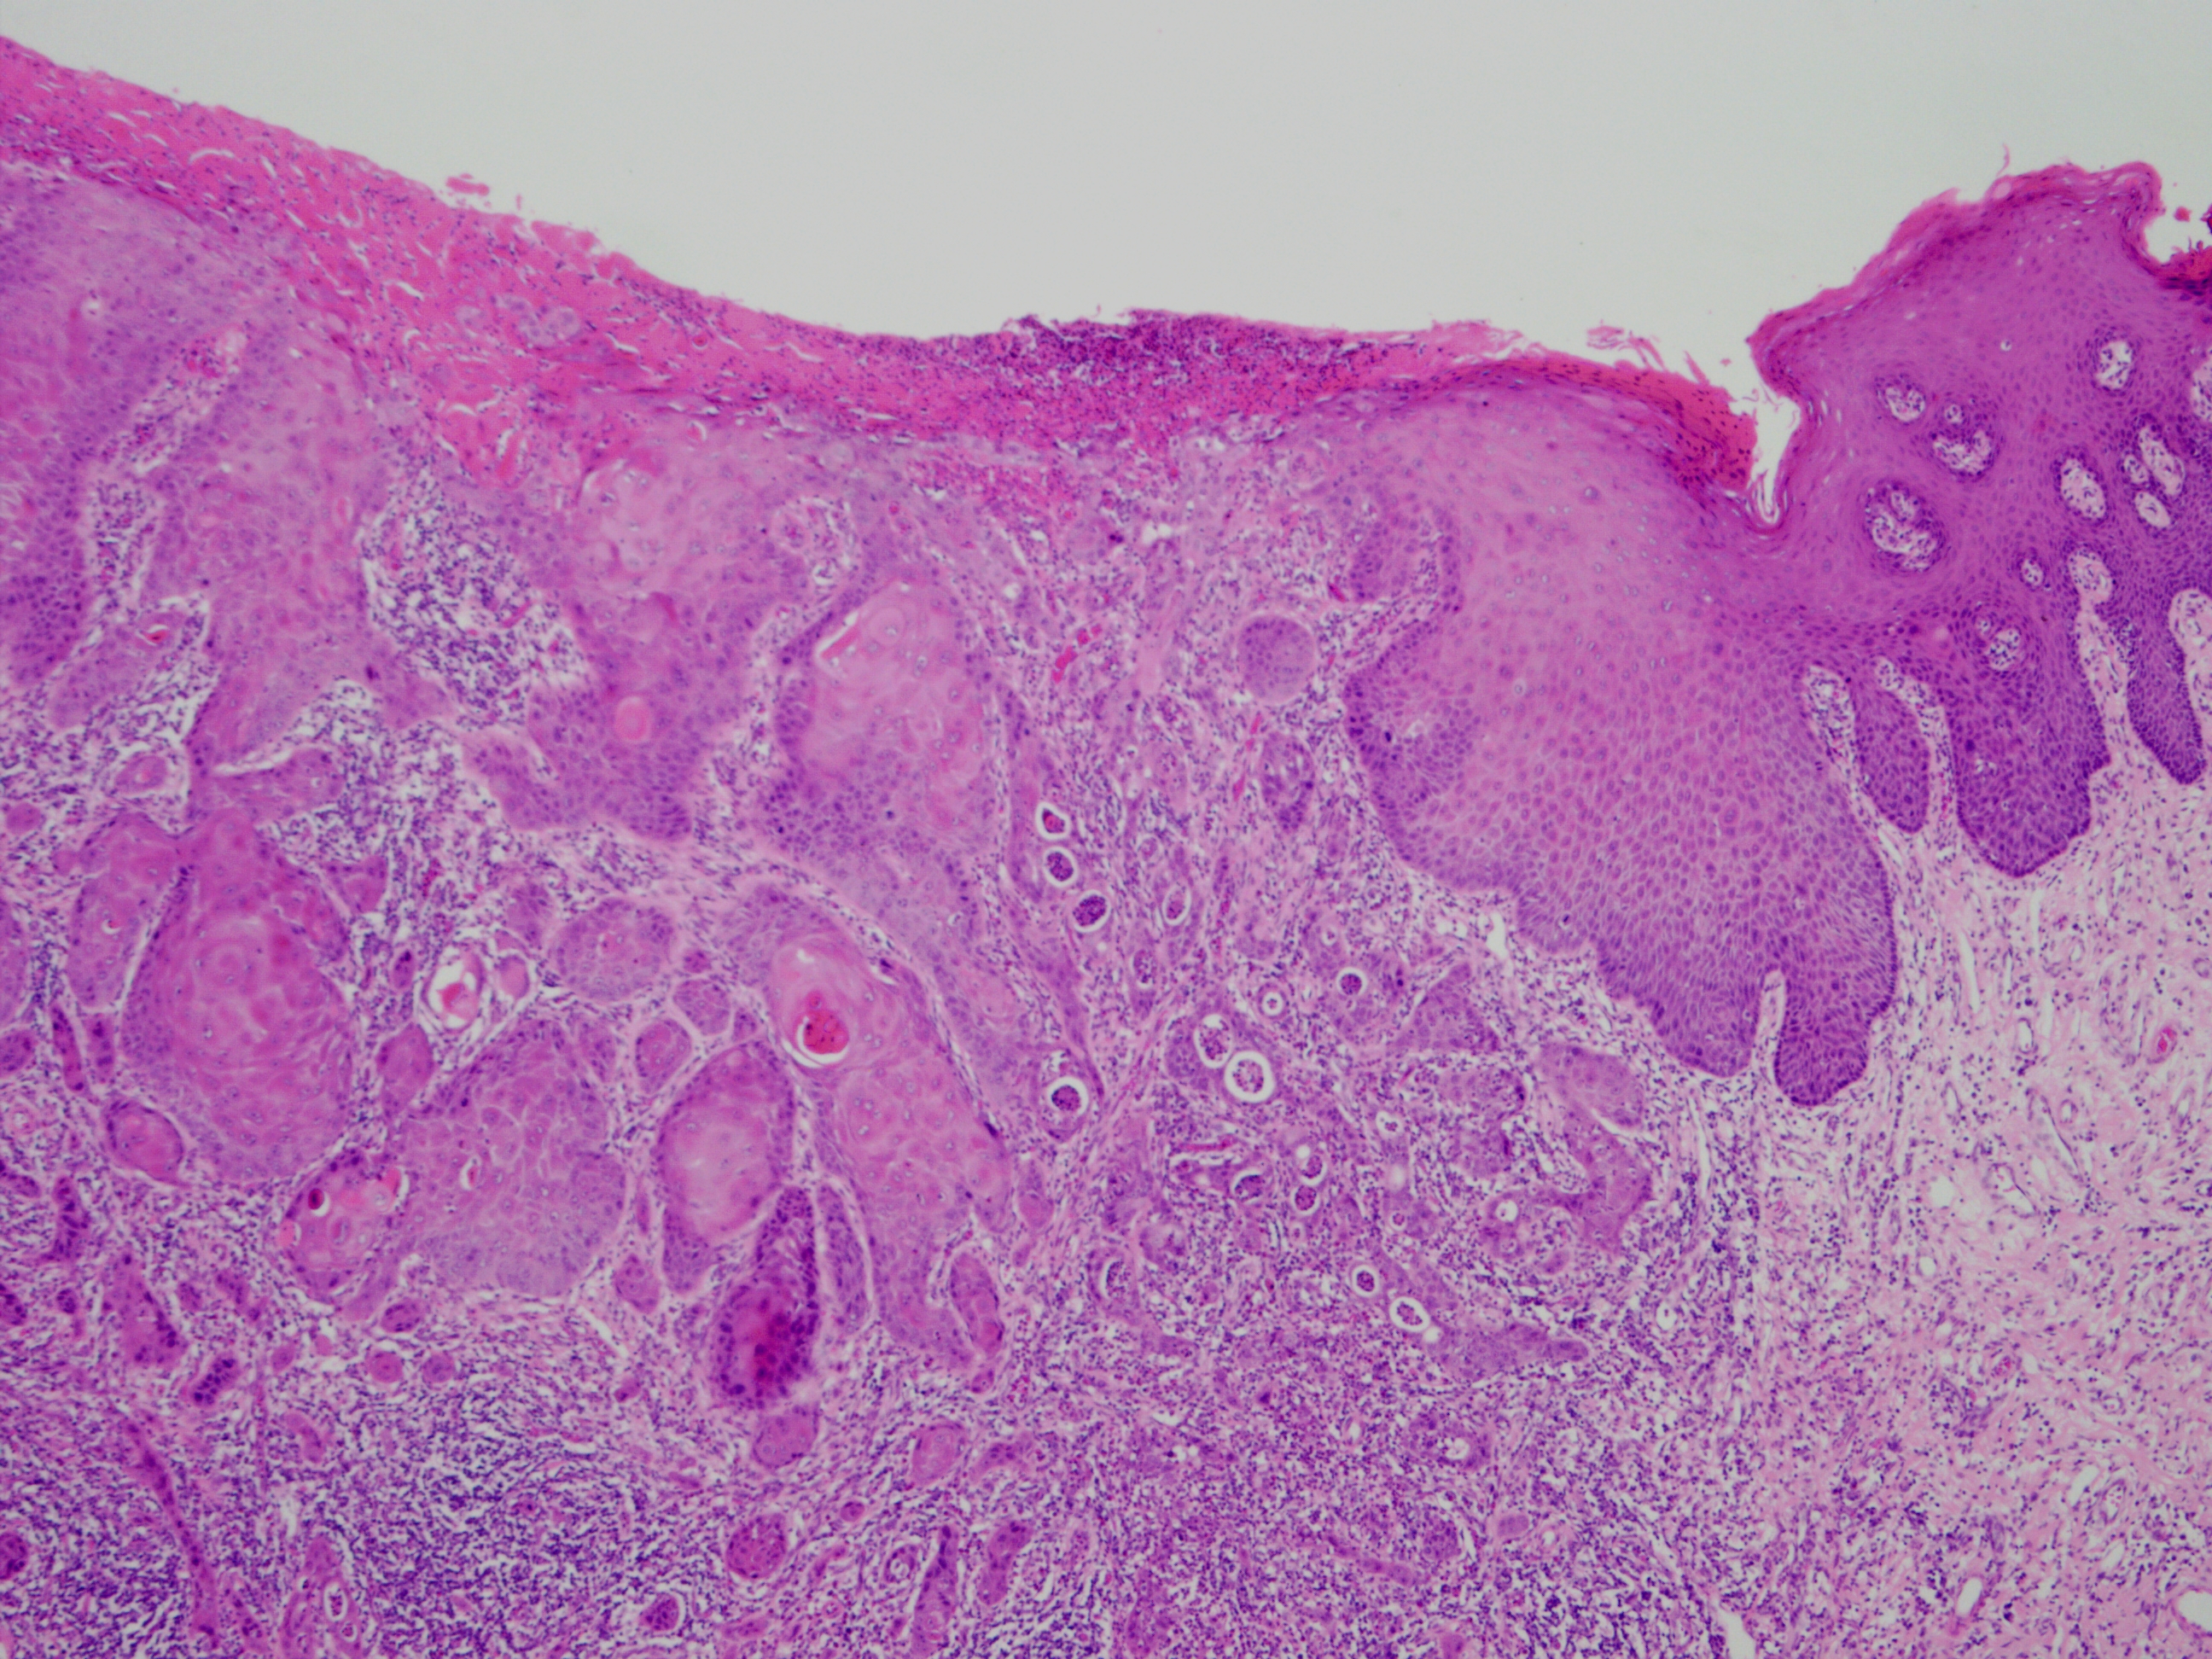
Figure 1. H&E, 4× objective.
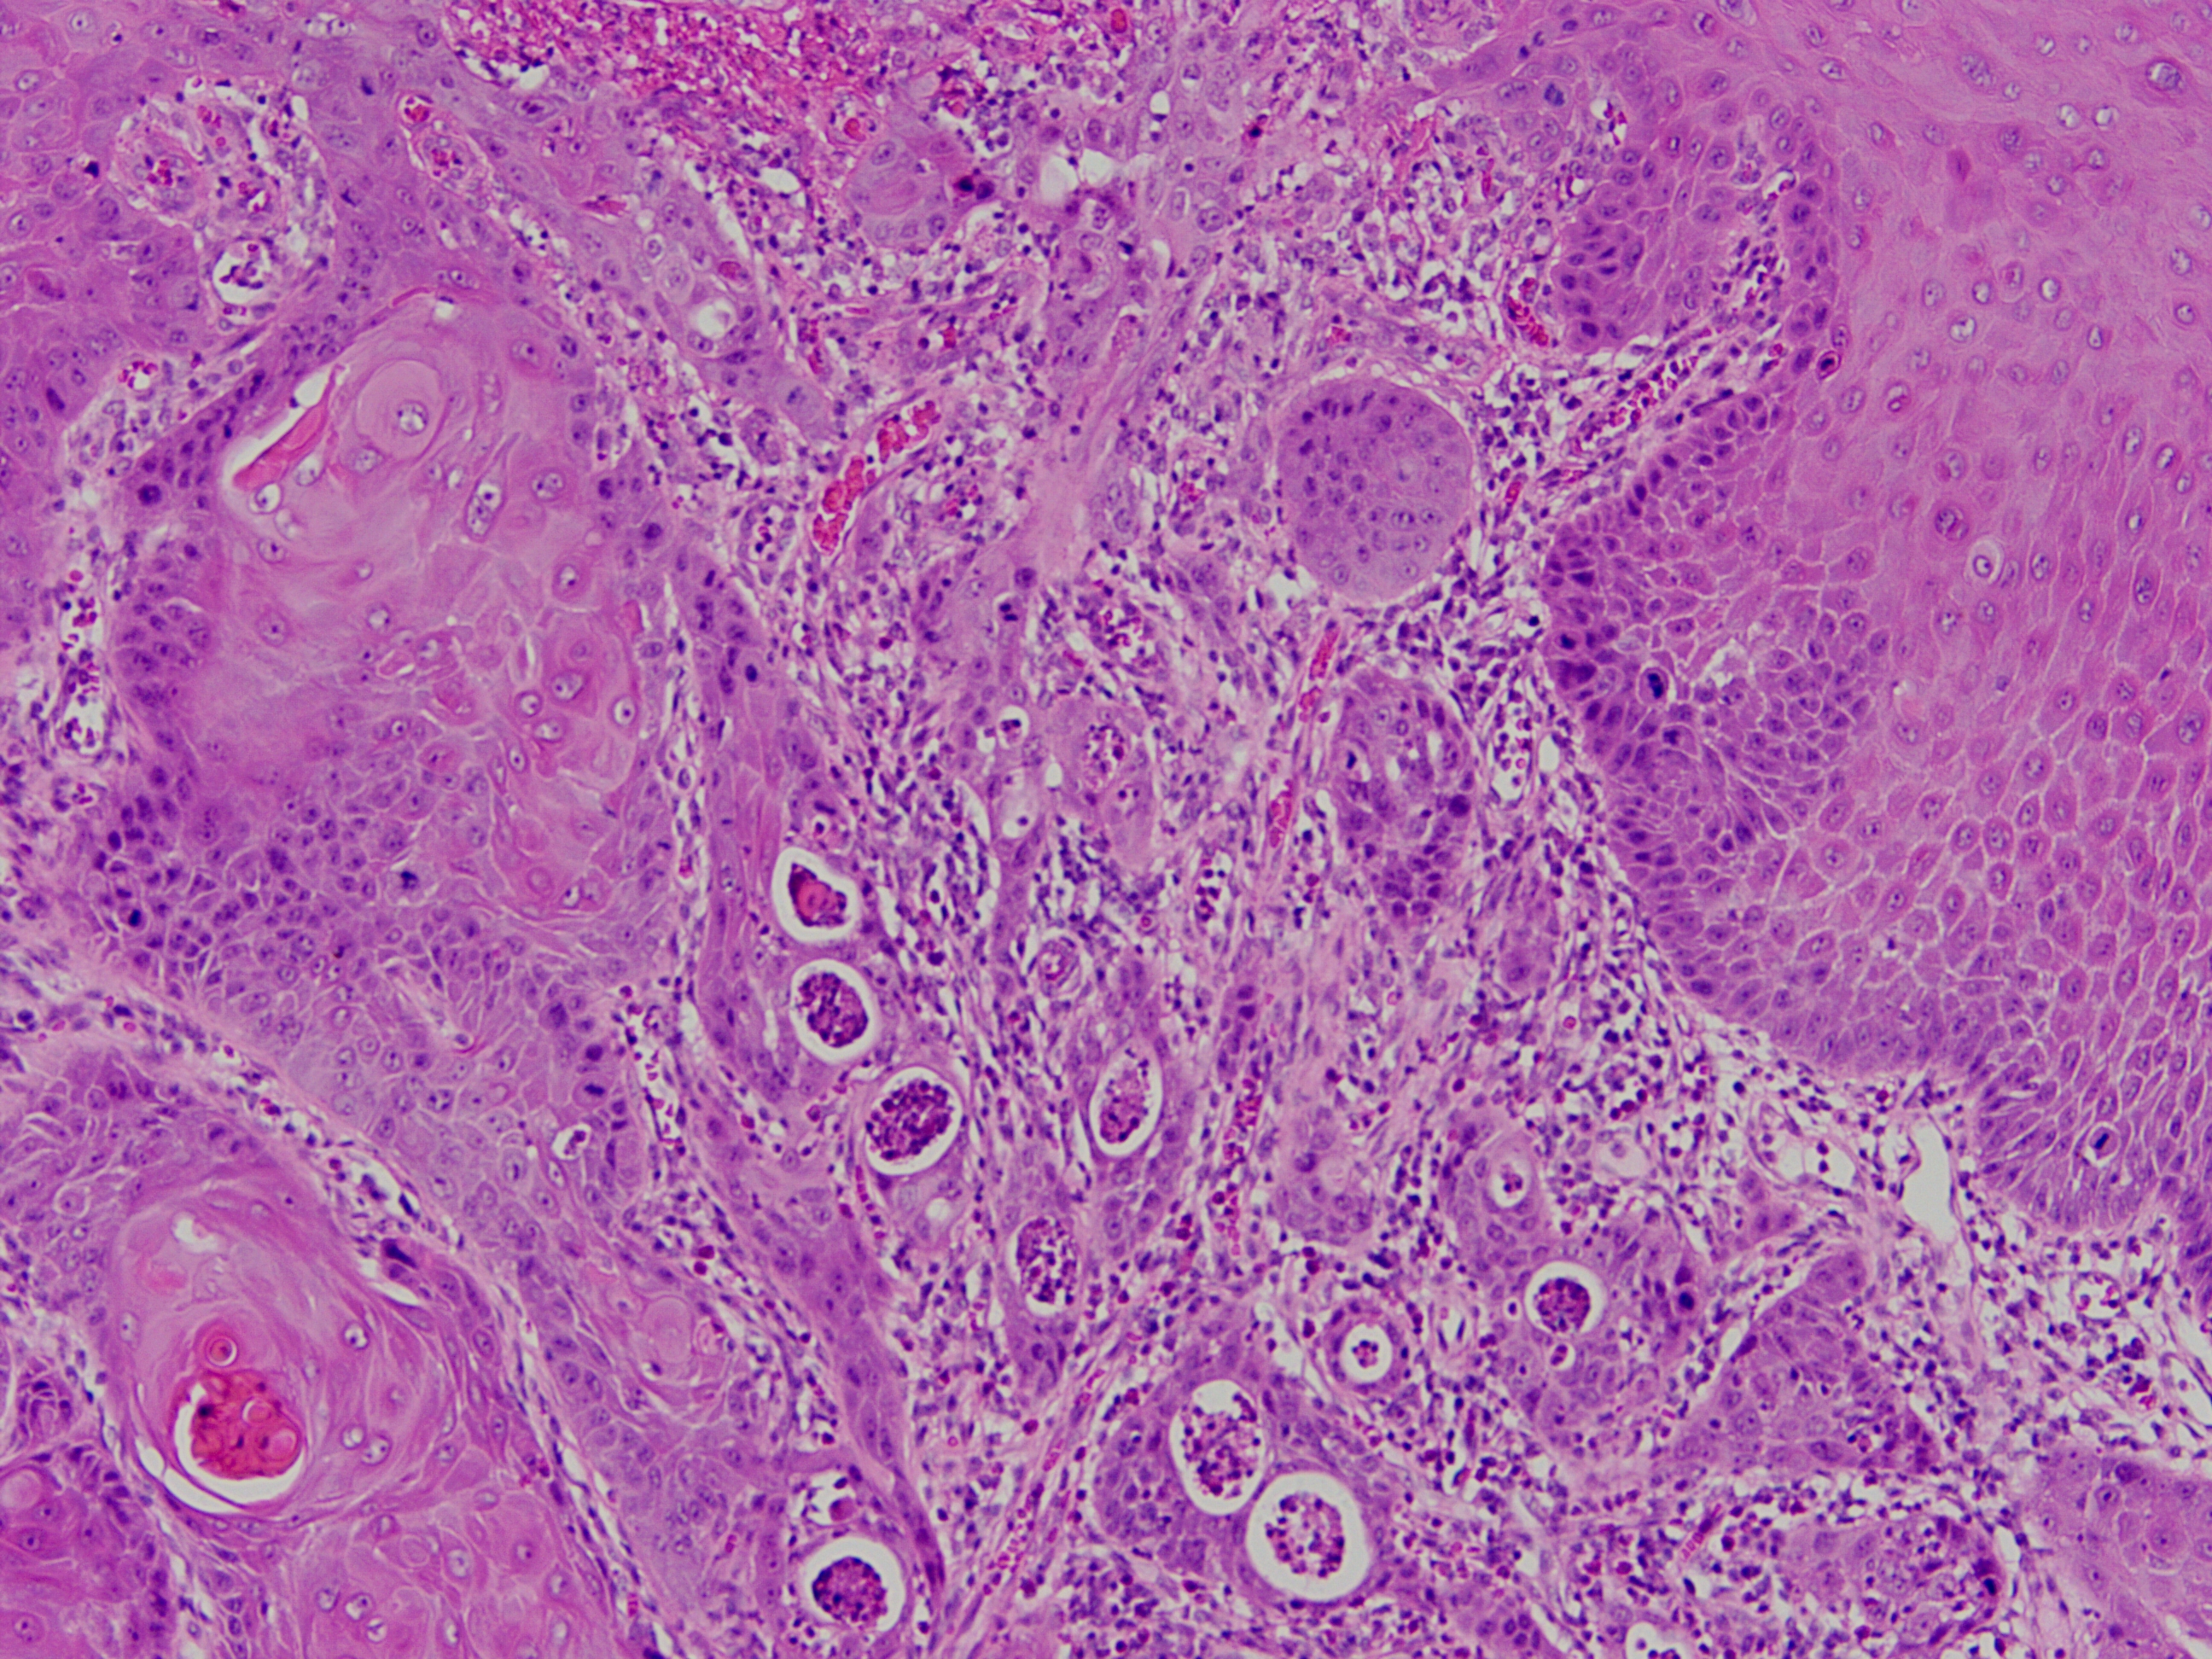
Figure 2. H&E, 10× objective.
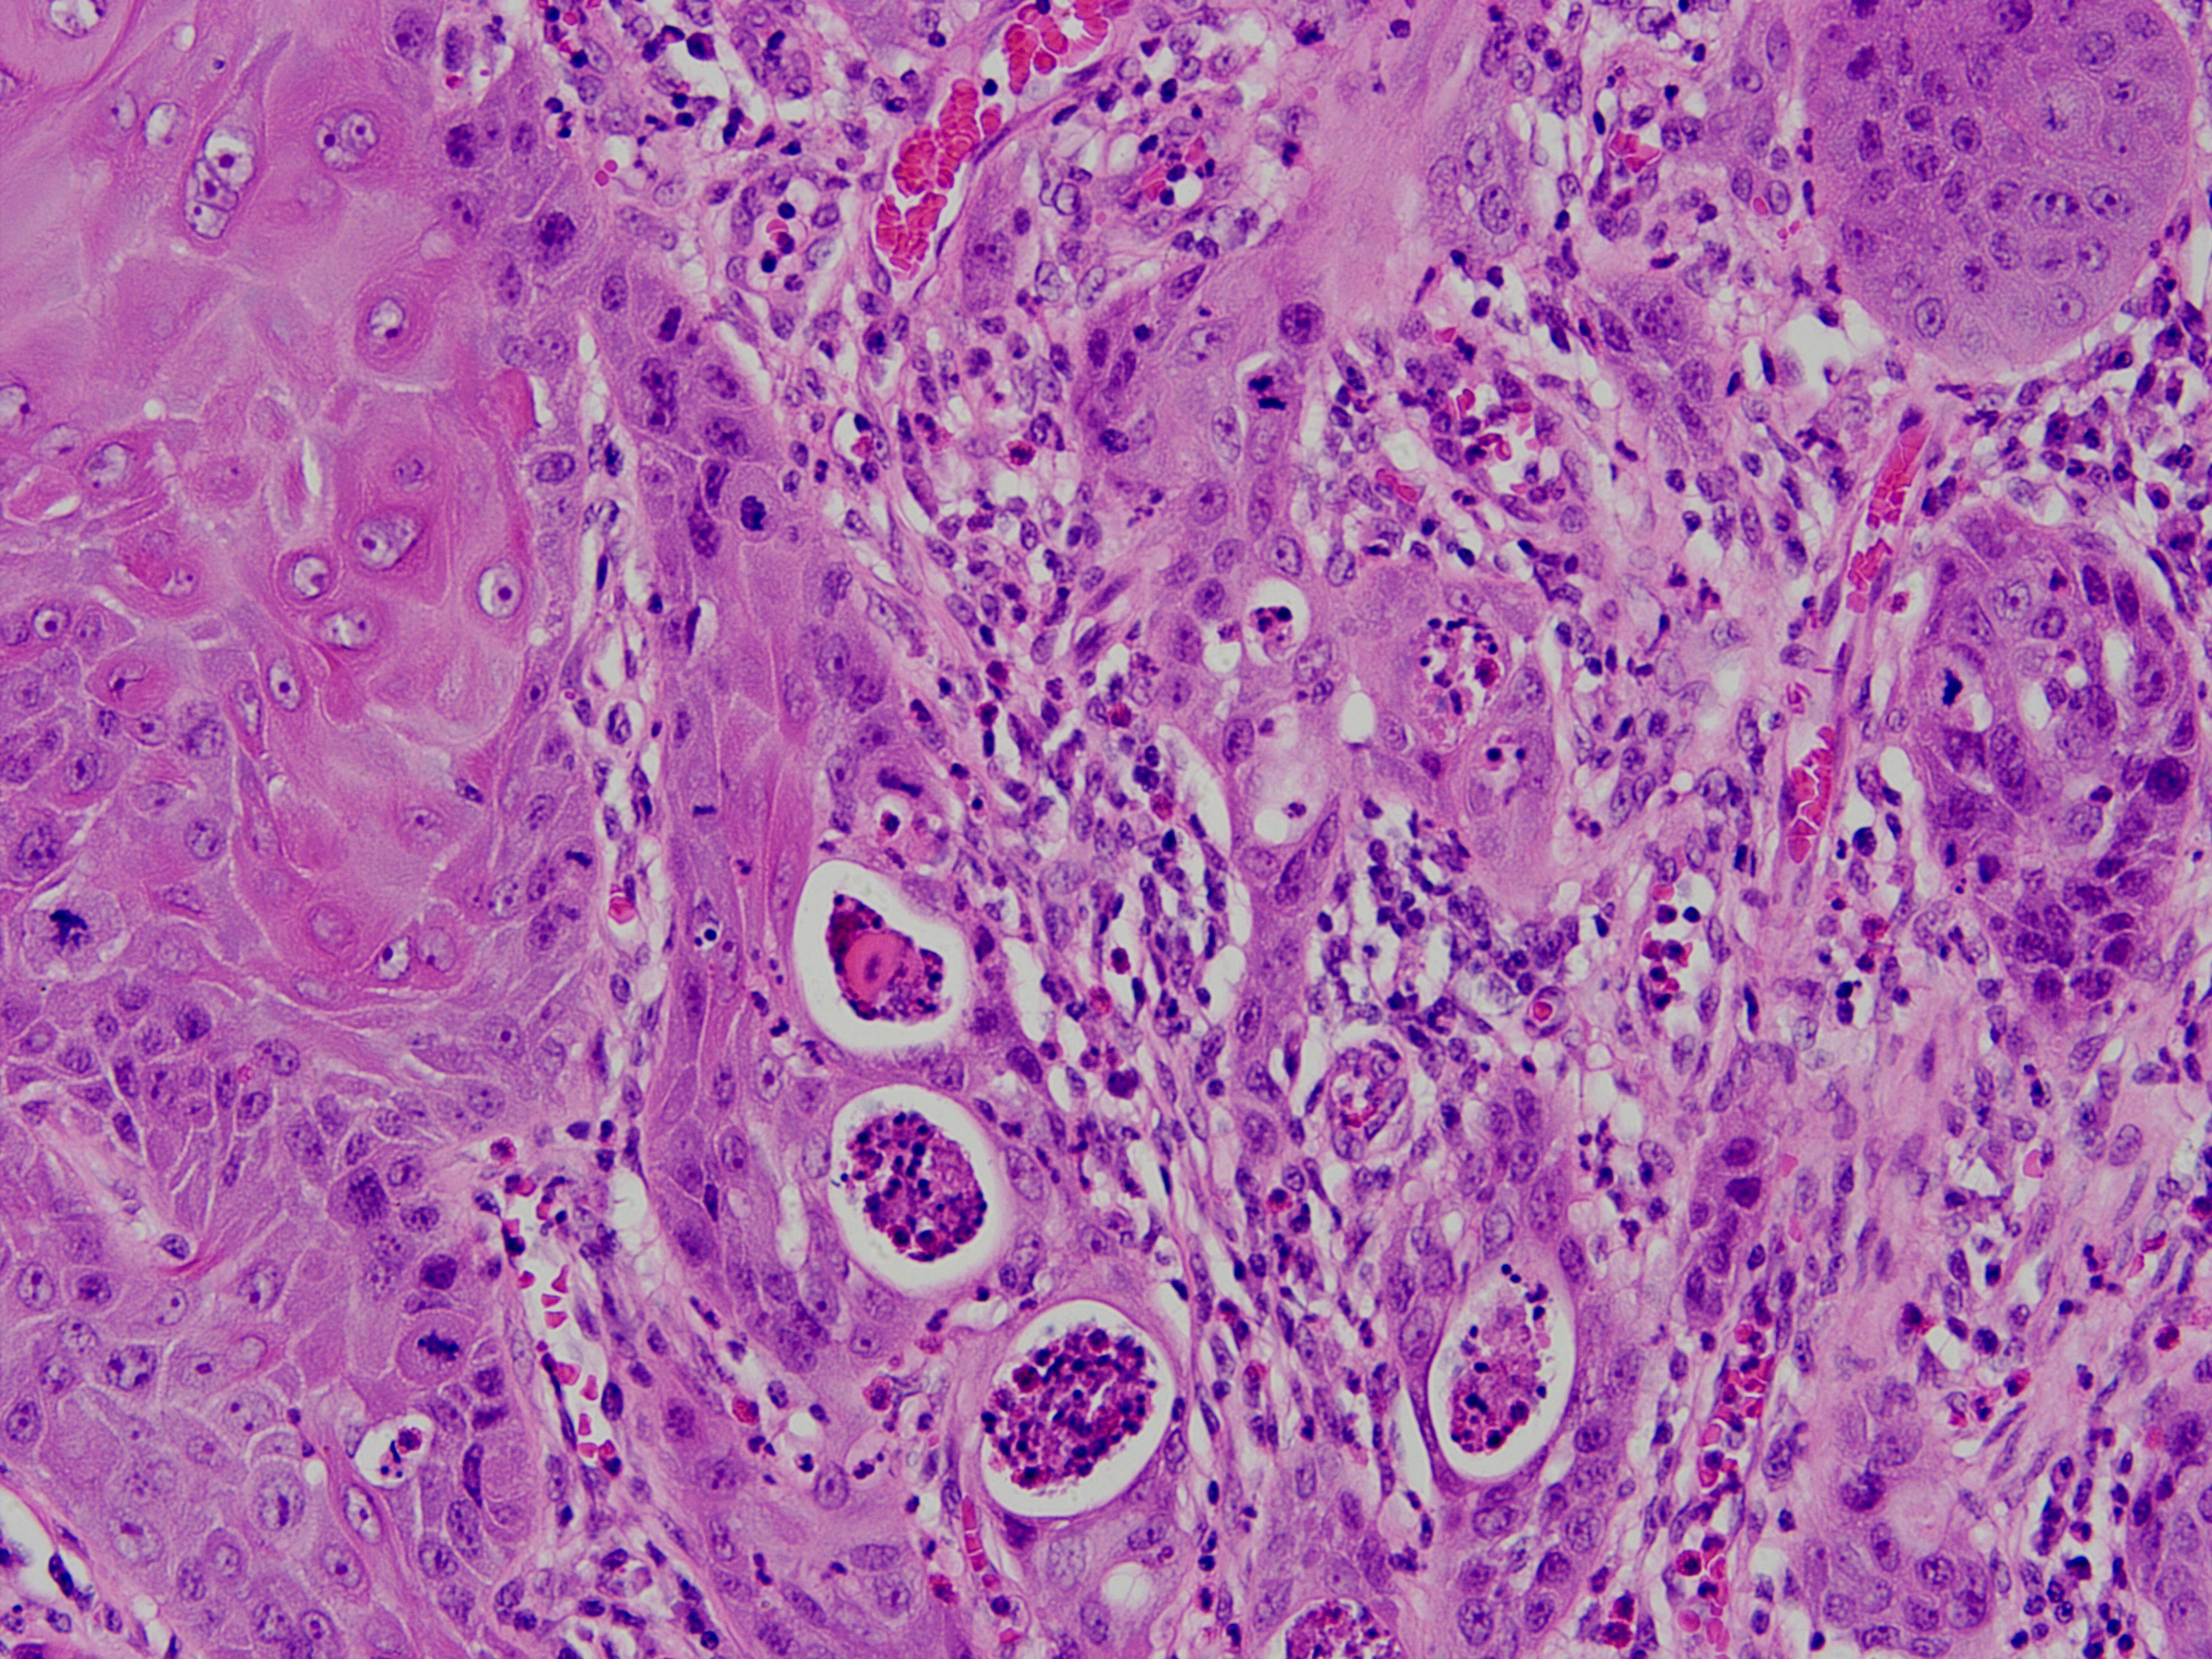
Figure 3. H&E, 20× objective.
Histology of a lesion of the tongue (H&E). The pathologist photographed the tumor.
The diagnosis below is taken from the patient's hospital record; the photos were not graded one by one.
{
  "diagnosis": "squamous cell carcinoma",
  "differentiation": "moderately differentiated"
}